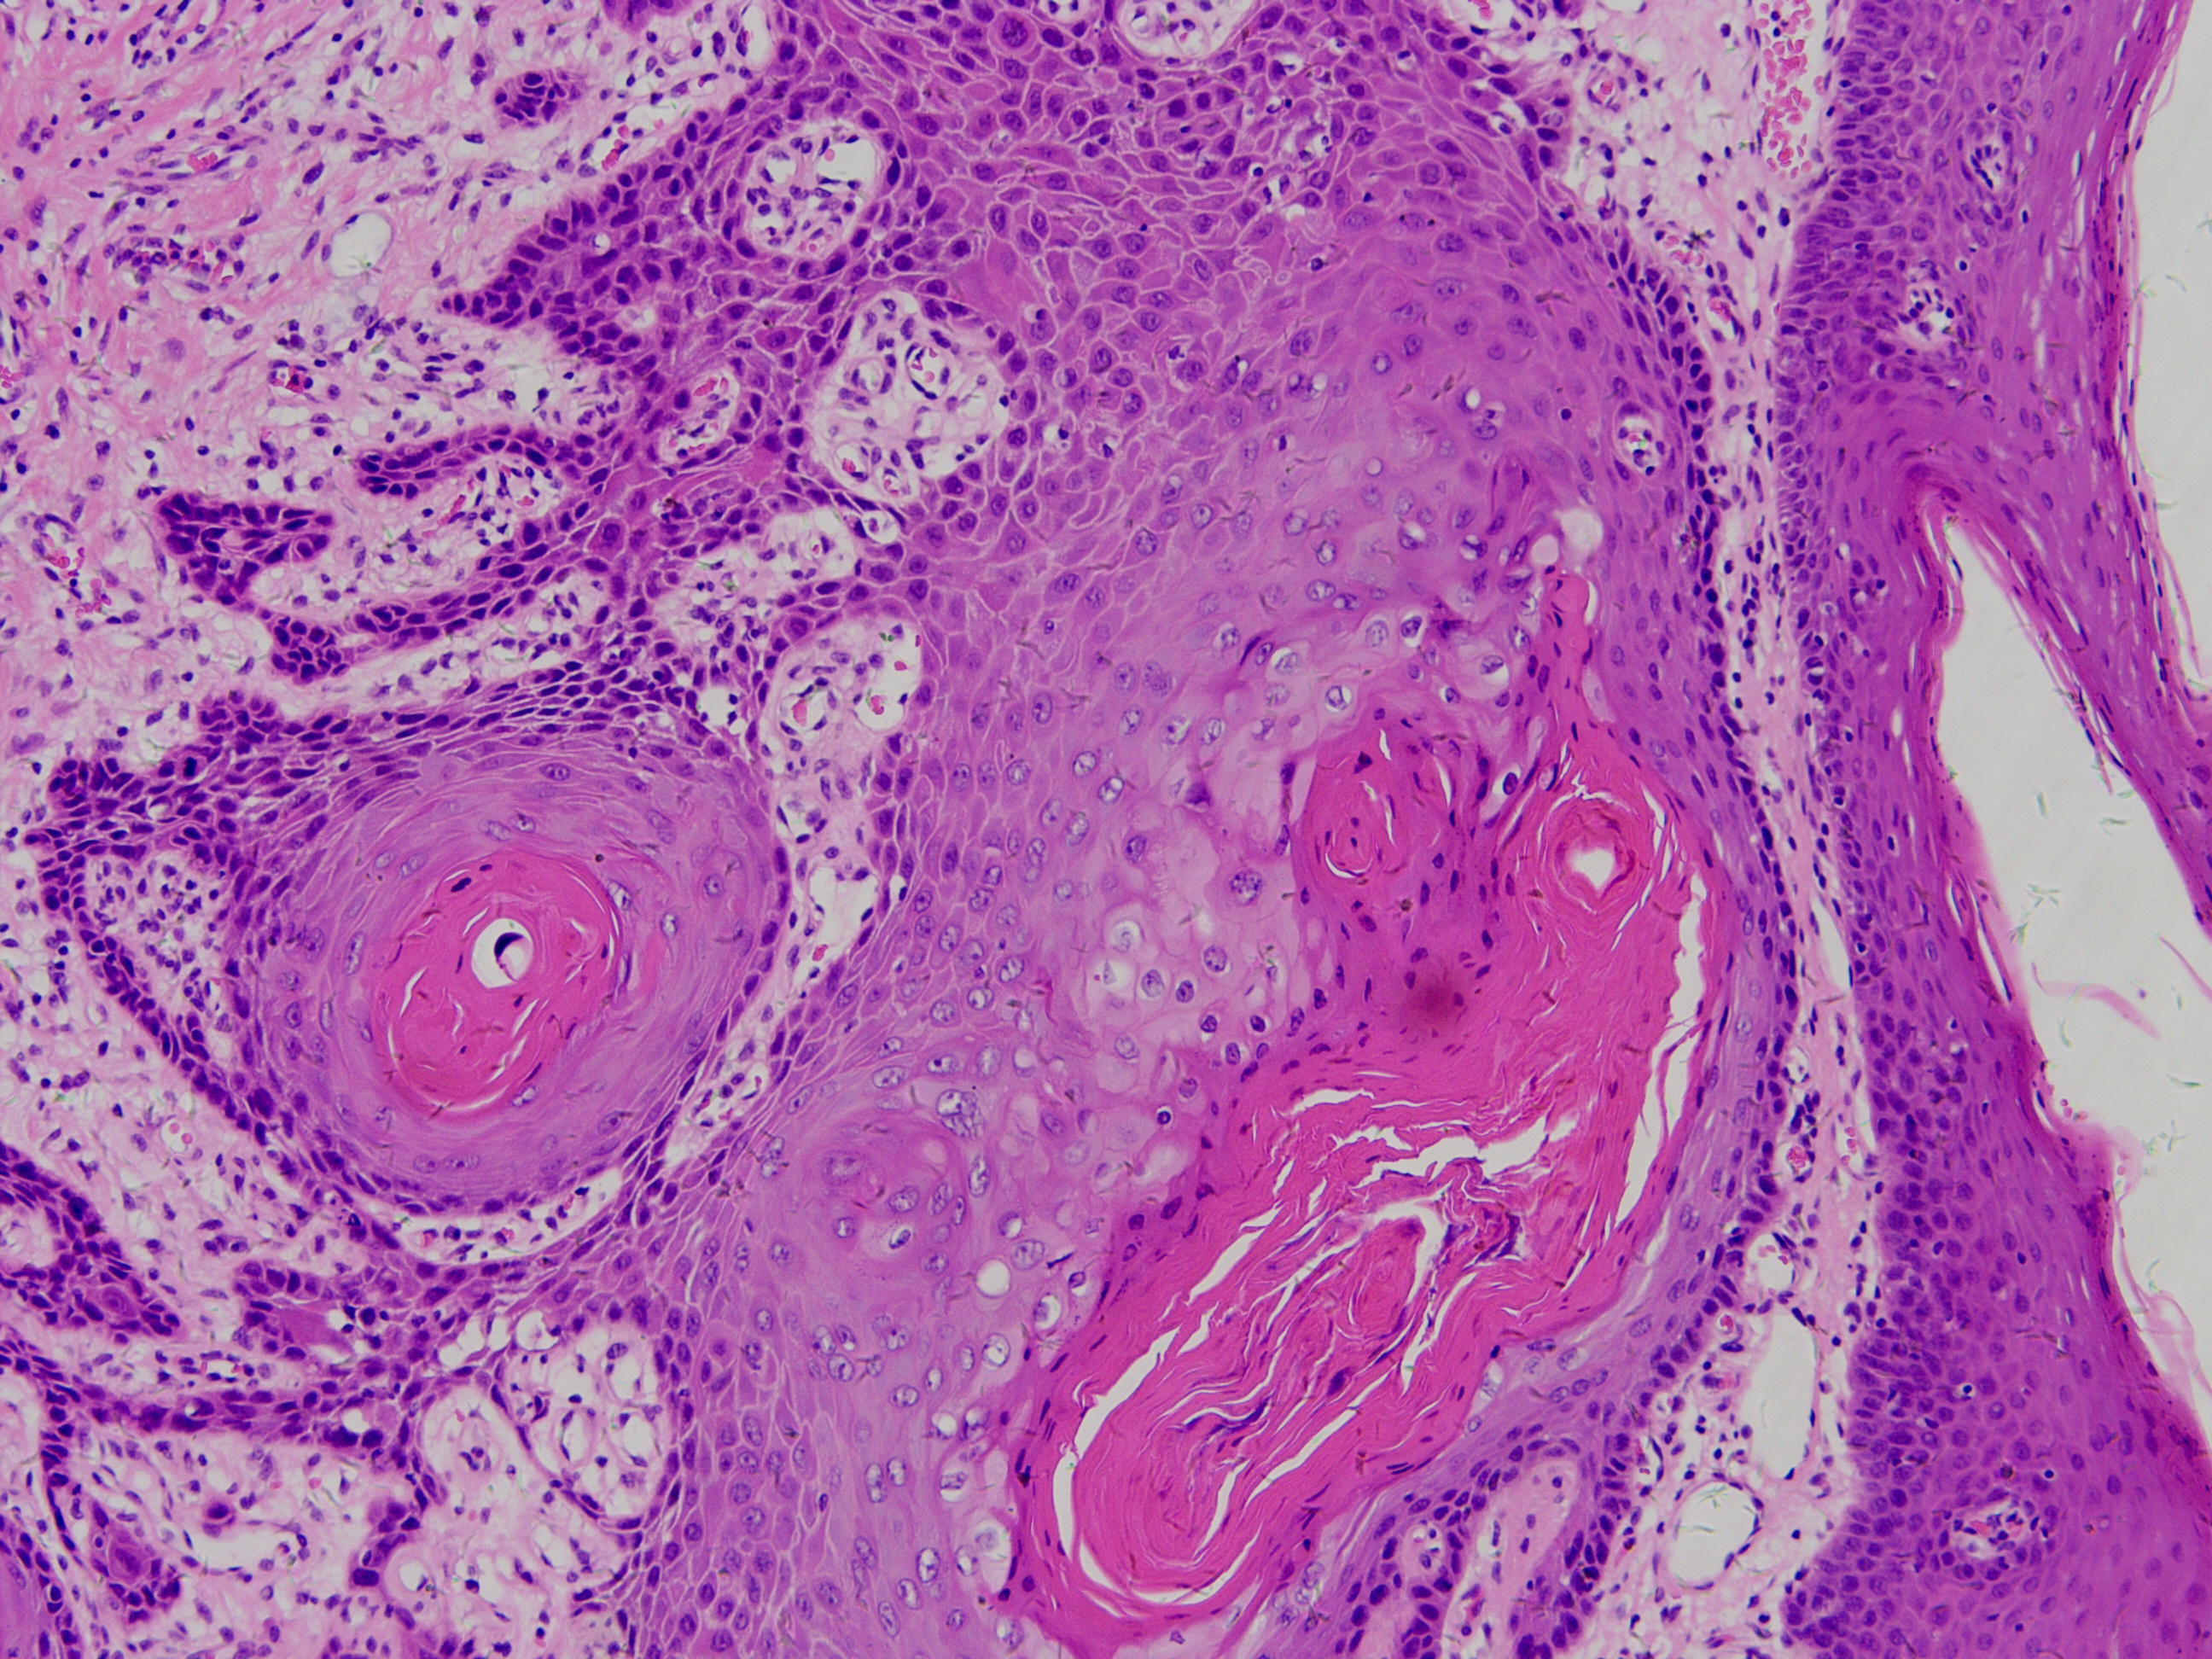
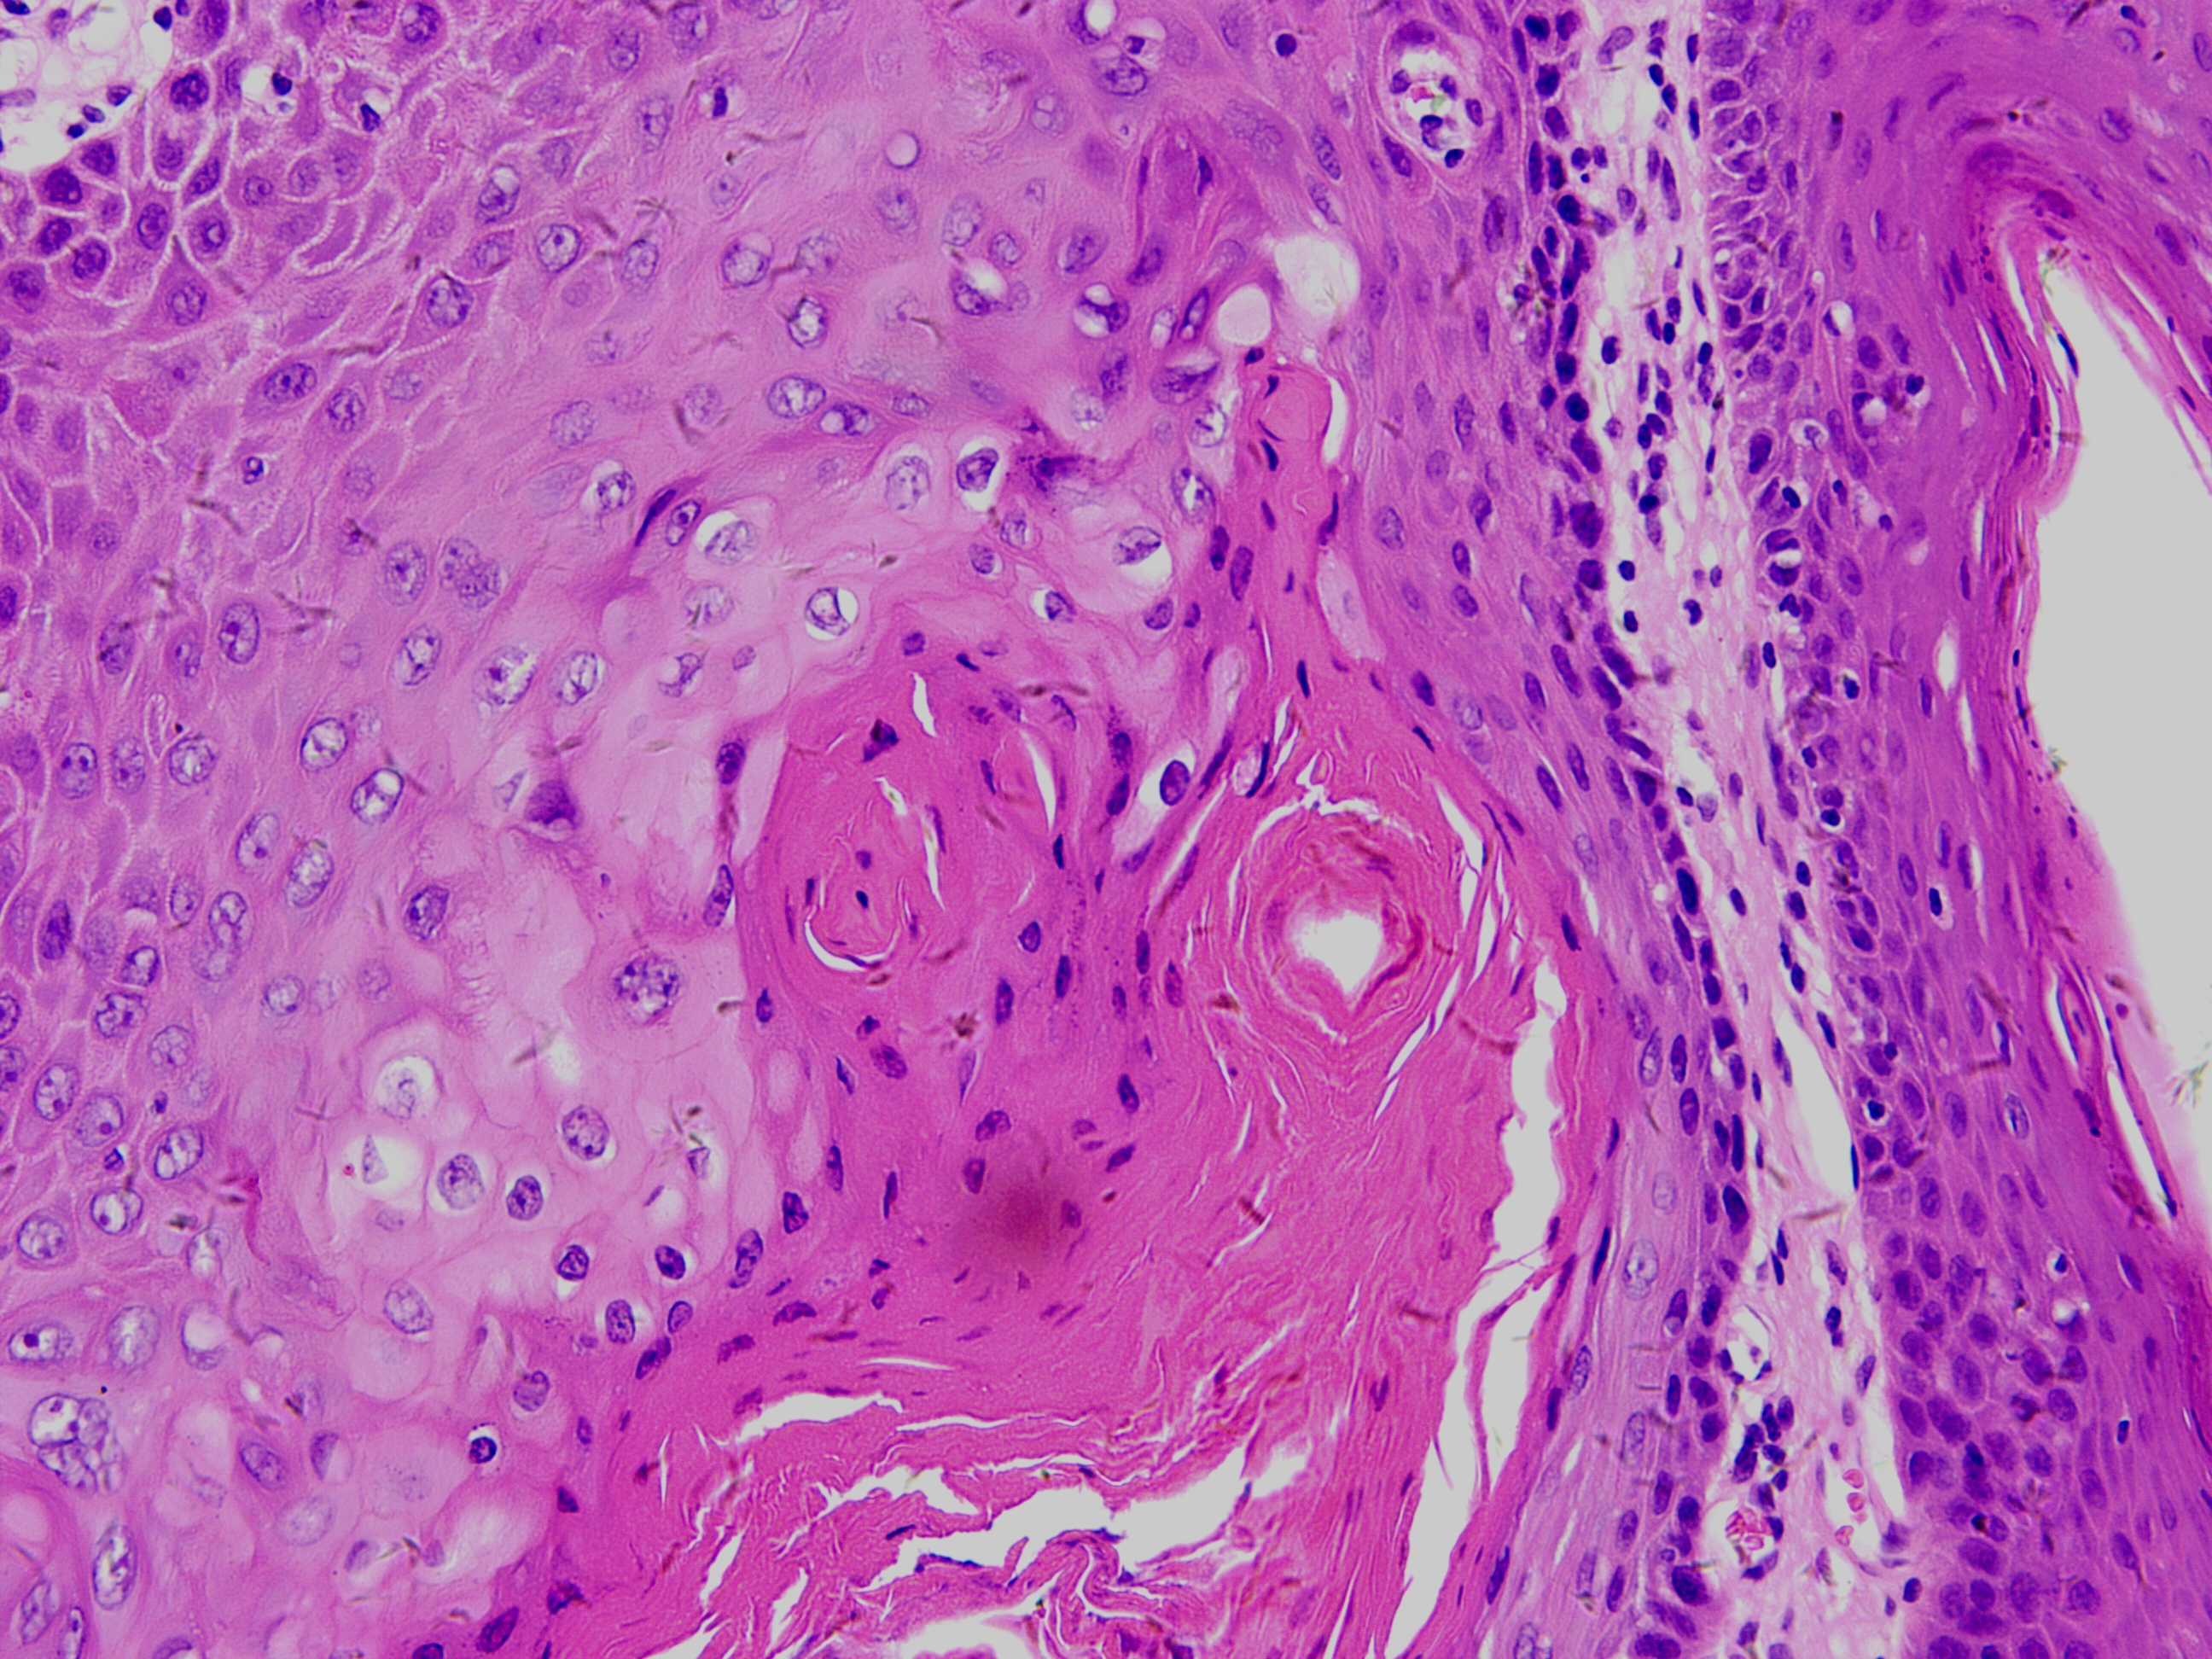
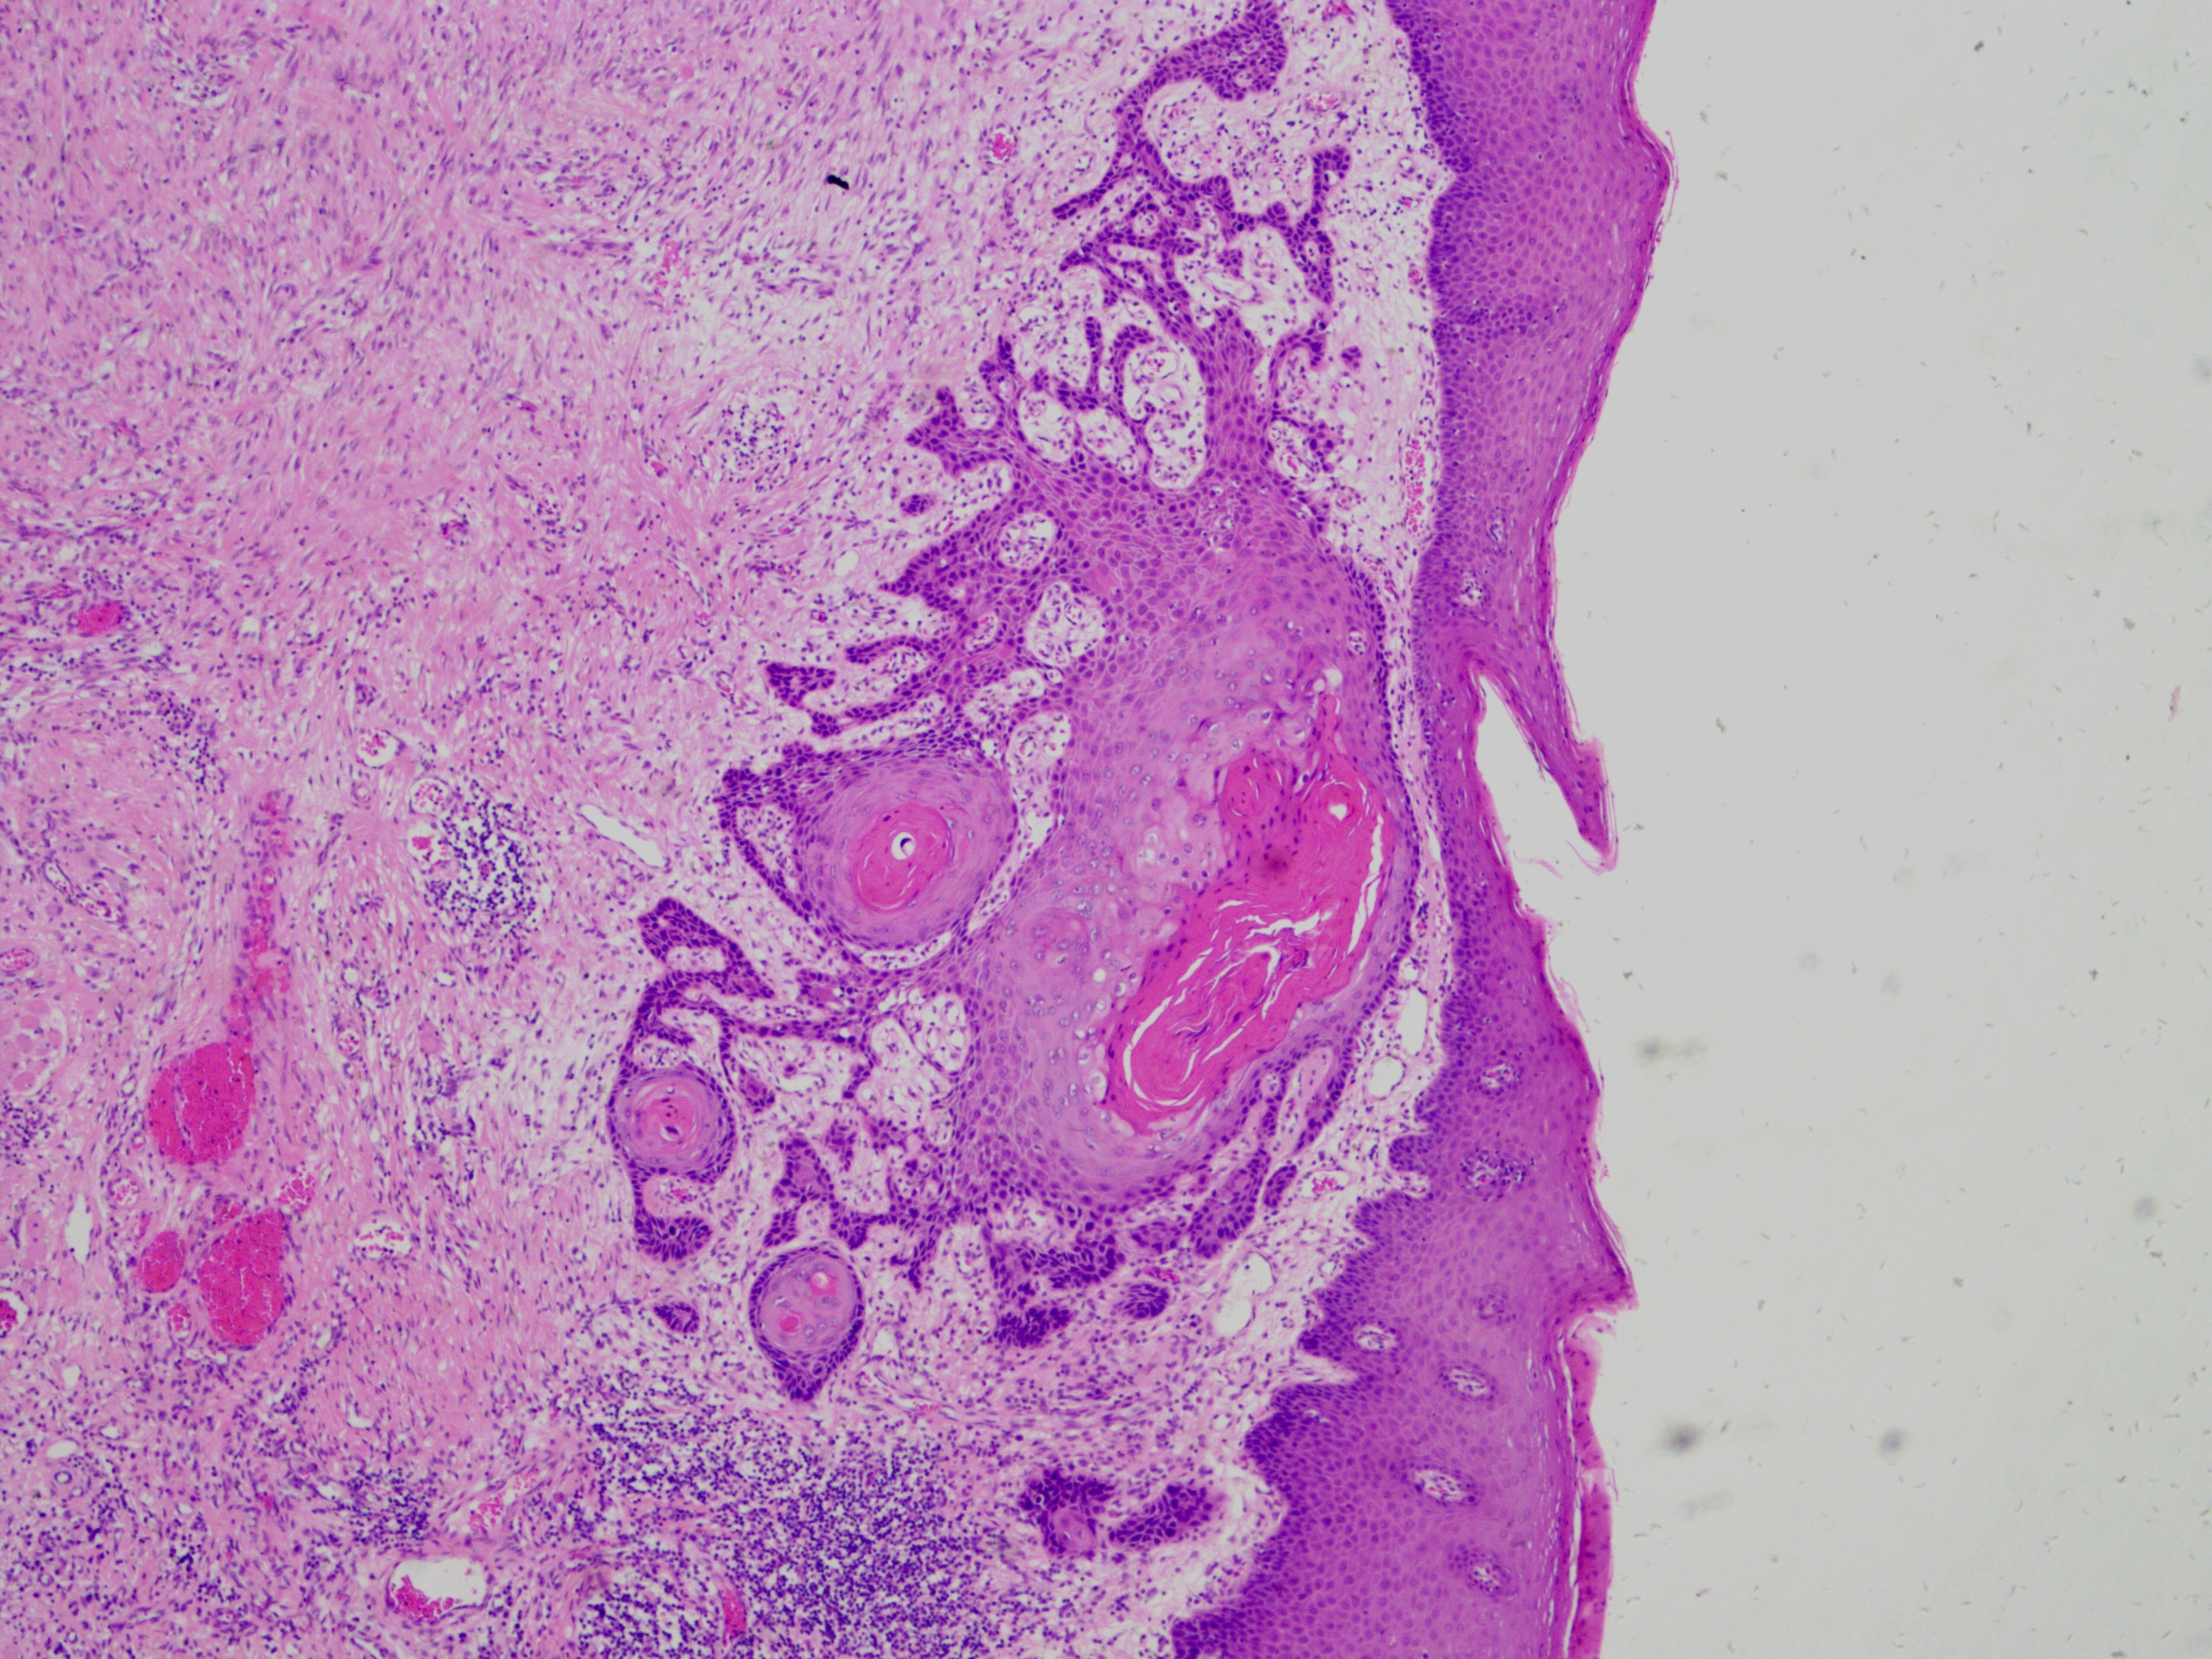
Paraffin section from the tongue, H&E: three microscope photos from the tumor at ×100, ×200 and ×40, in that order.
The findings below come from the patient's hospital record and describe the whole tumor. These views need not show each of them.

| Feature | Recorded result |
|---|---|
| Diagnosis | squamous cell carcinoma |
| Tumor differentiation | well differentiated |
| Intravascular tumor emboli | none recorded |
| Perineural invasion | none recorded |
| Metastasis to head and neck lymph nodes | none recorded |
| Surgical margin | clear of tumor |